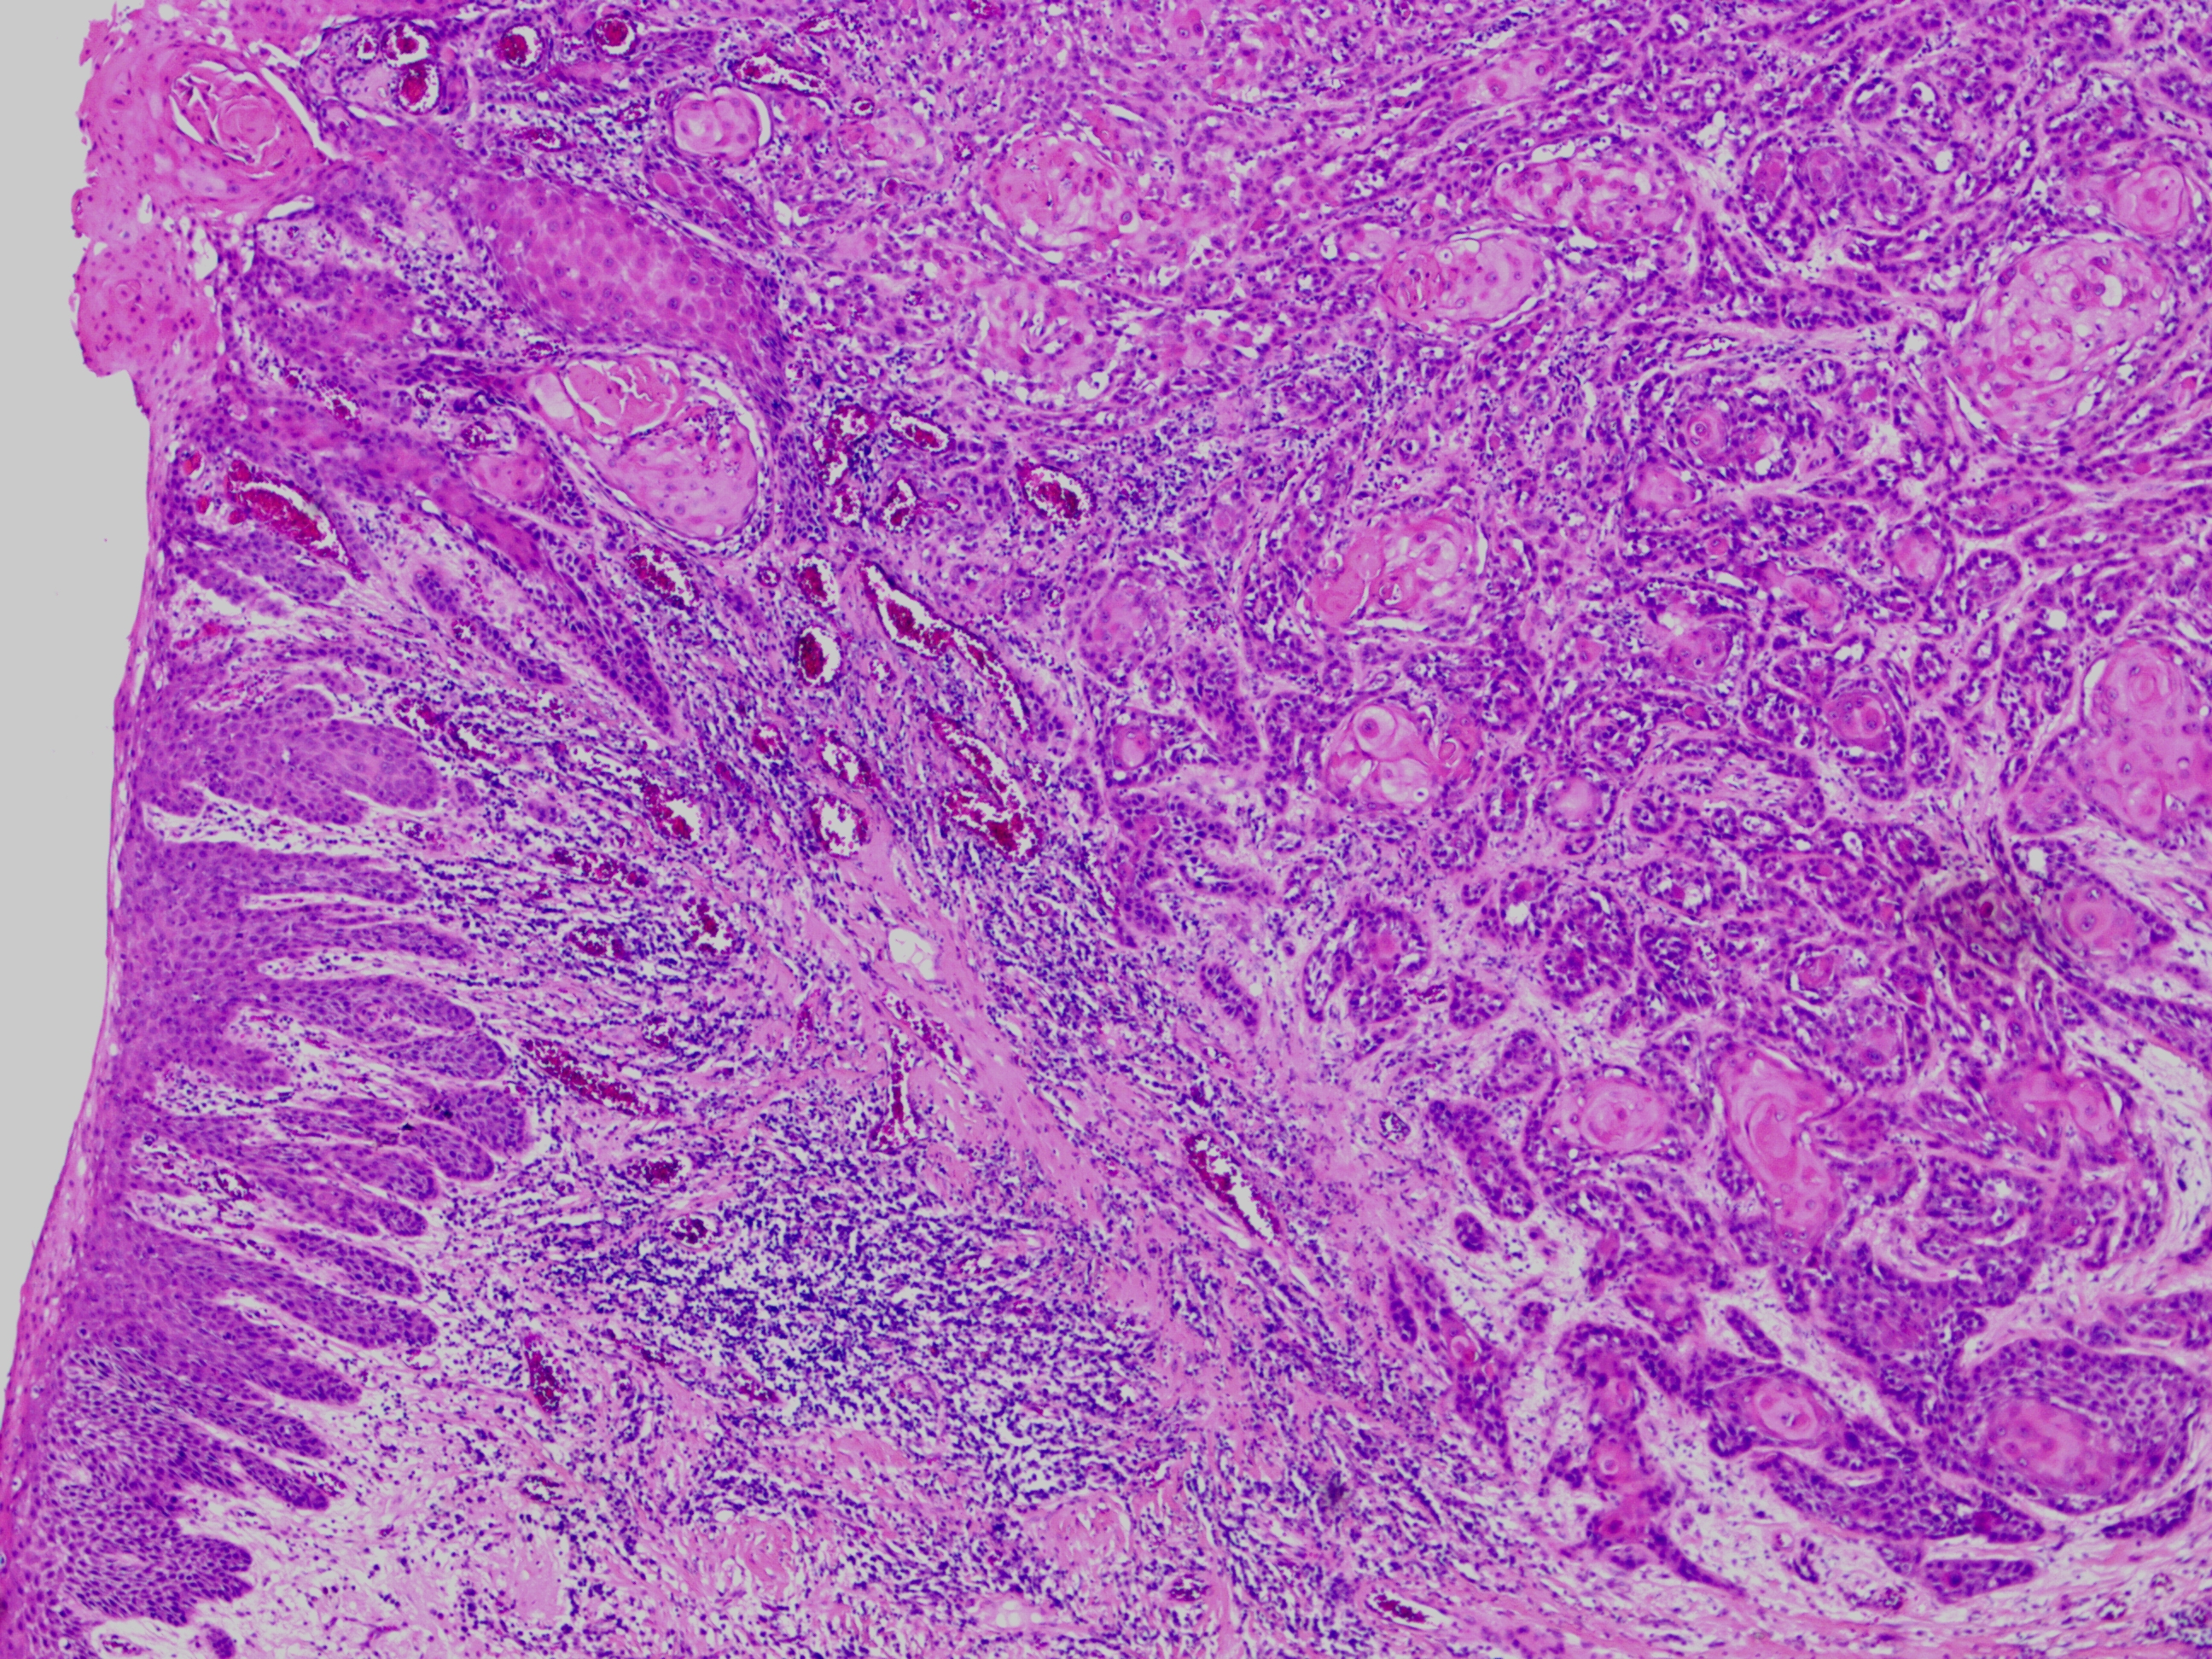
Figure 1. H&E, total magnification 40×.
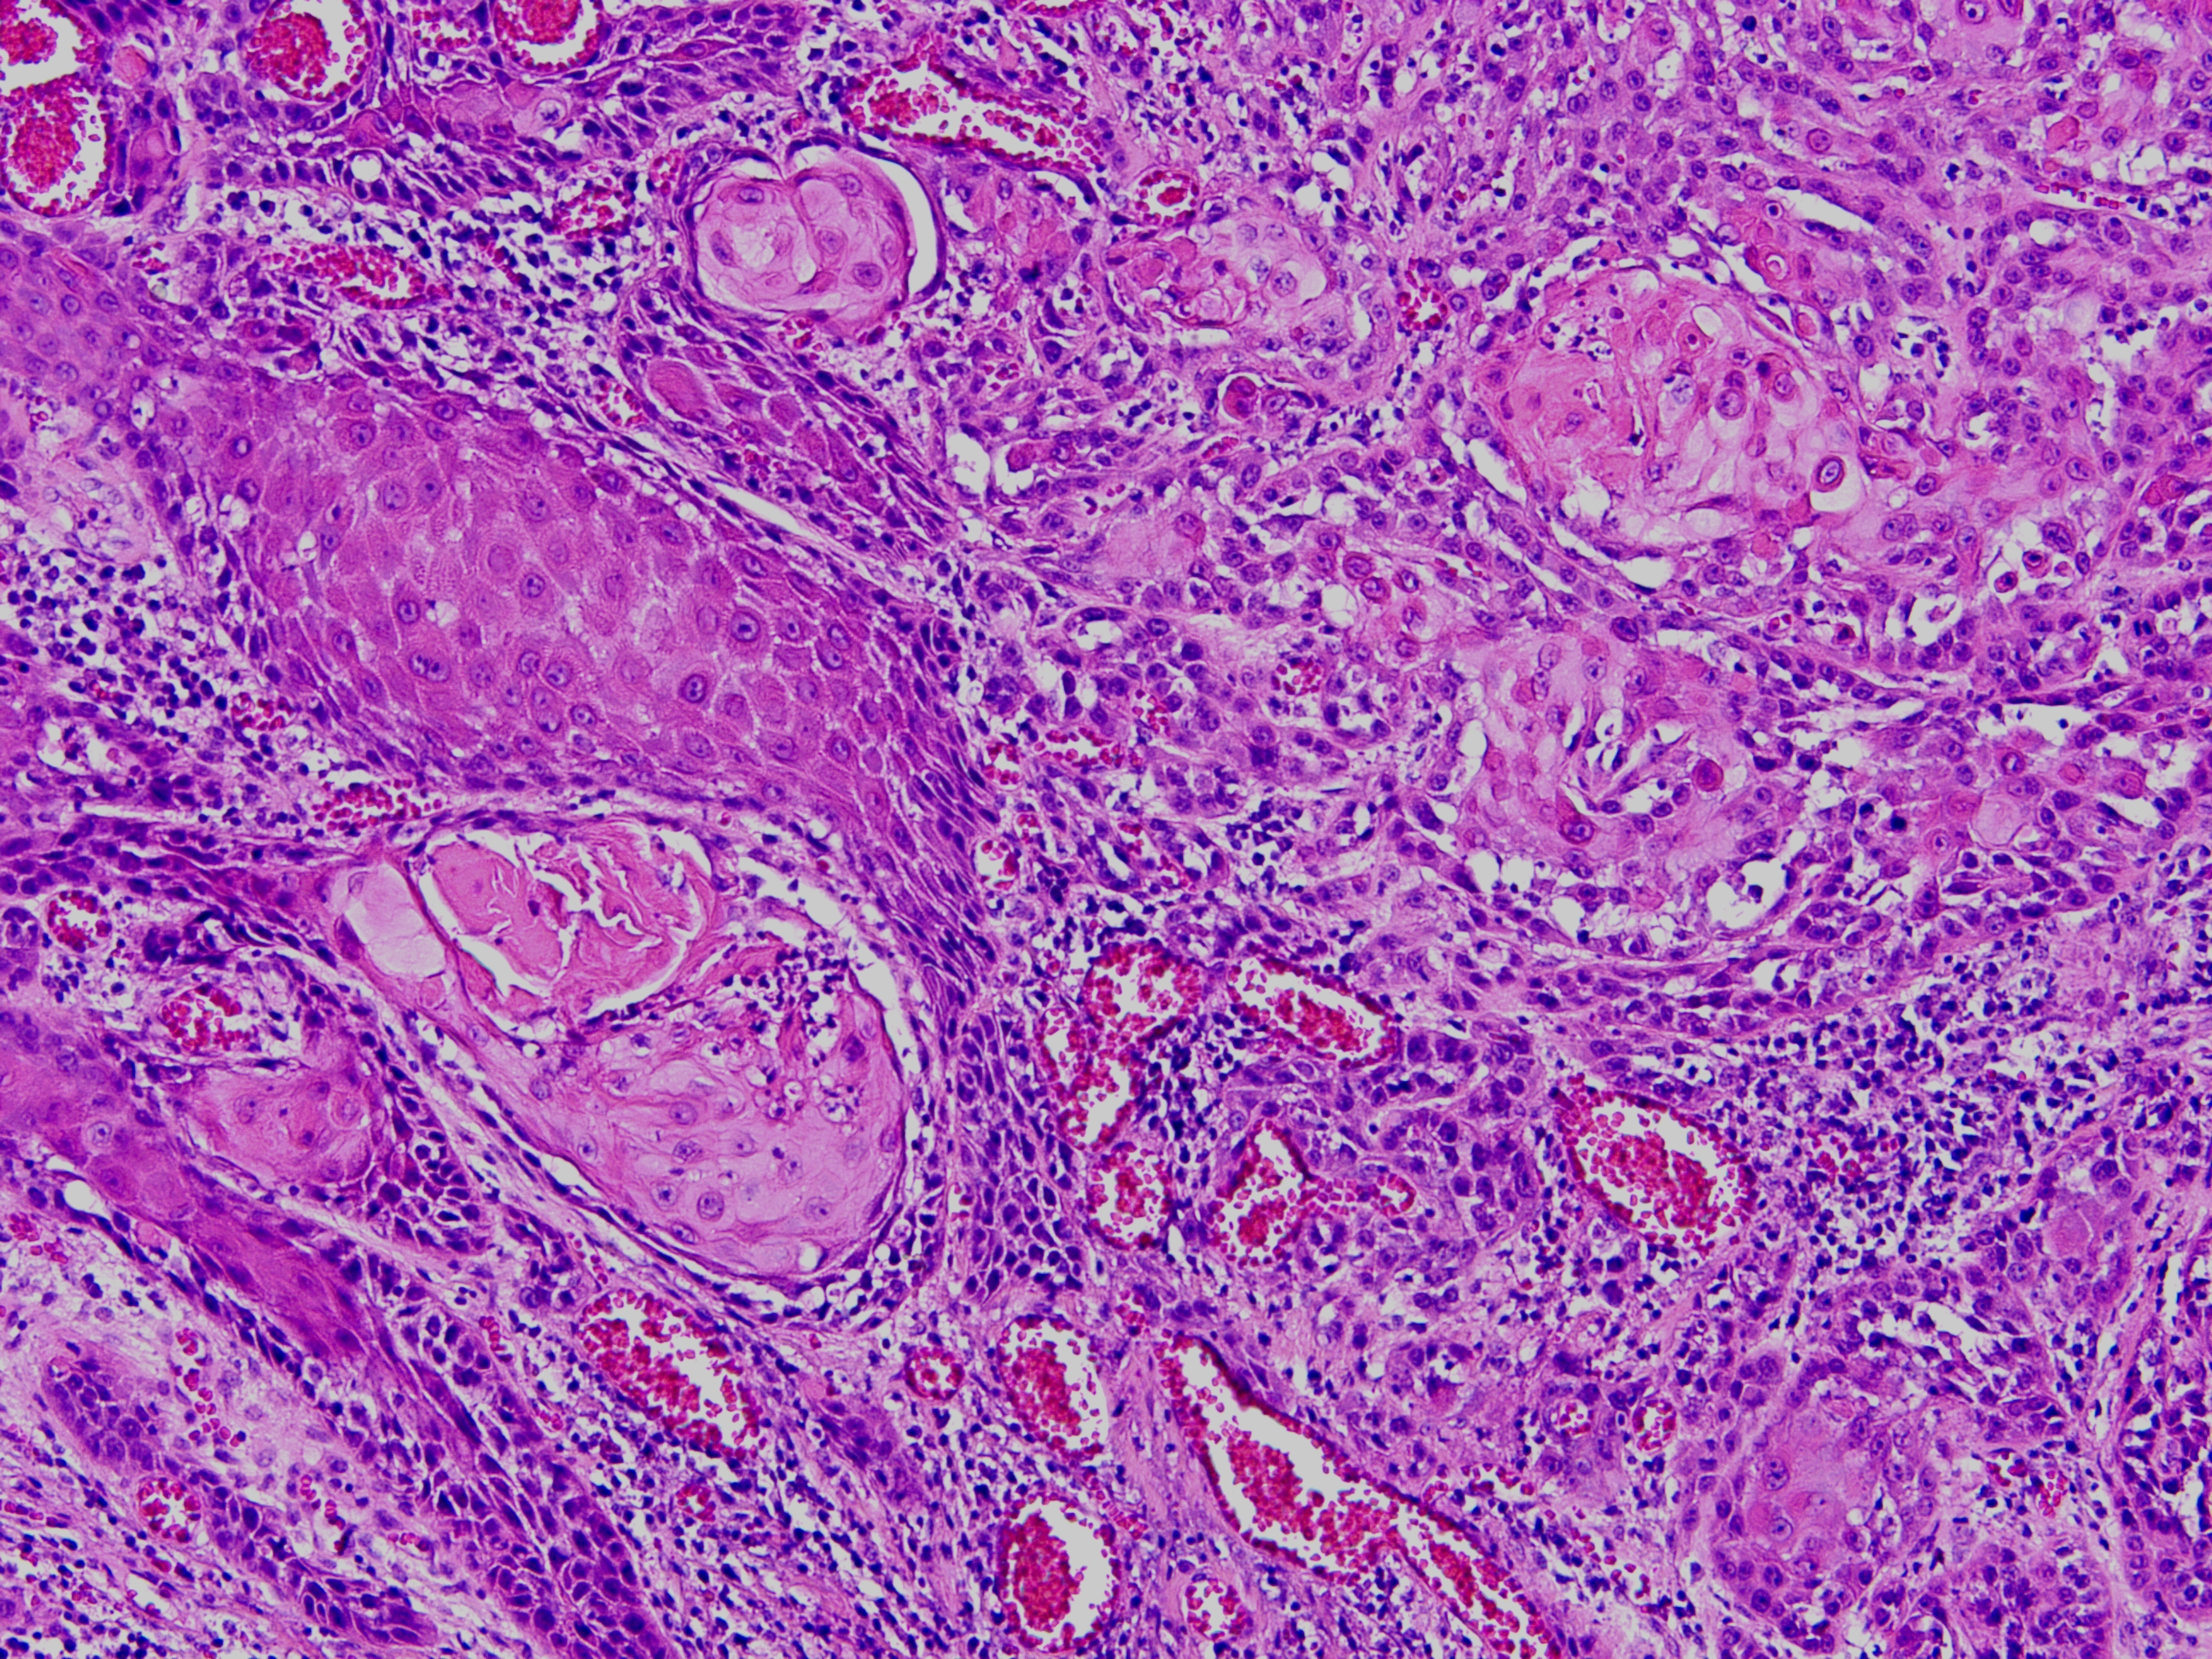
Figure 2. H&E, total magnification 100×.
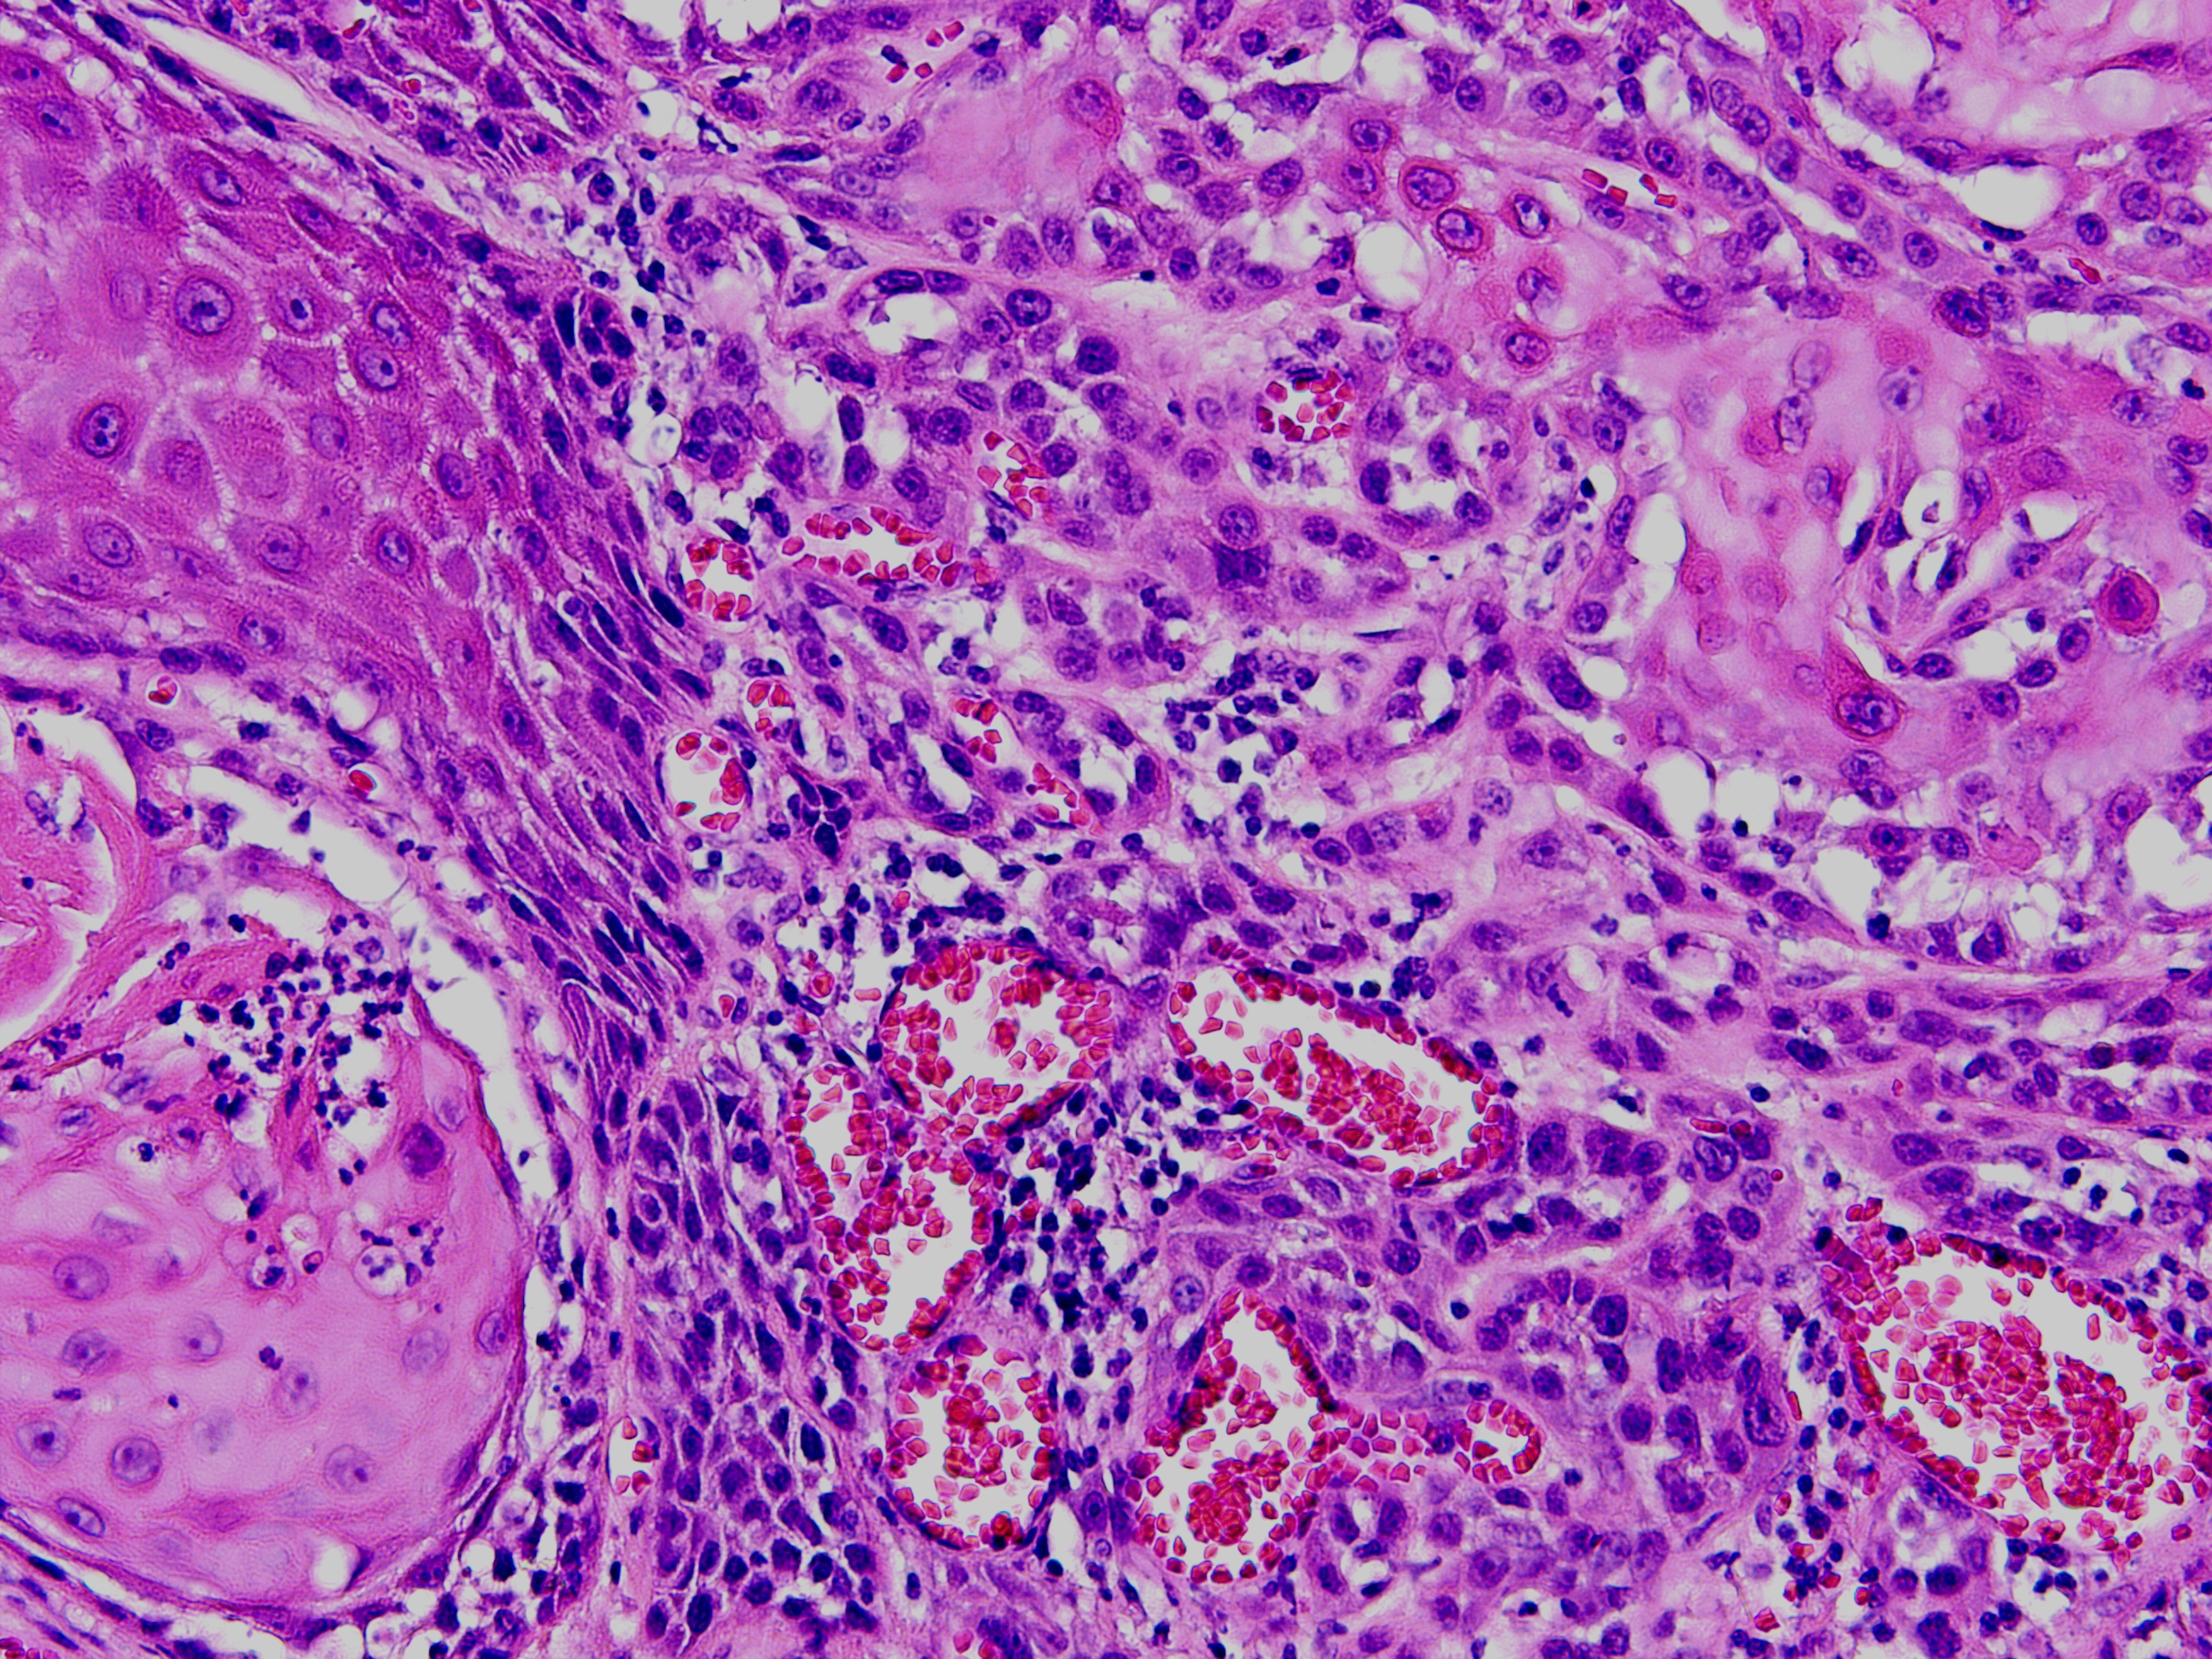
Figure 3. H&E, total magnification 200×.
Paraffin section from the gingiva or jaw, H&E: three views of one area from the tumor.
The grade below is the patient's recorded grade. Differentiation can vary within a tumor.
The diagnosis is squamous cell carcinoma, moderately differentiated.